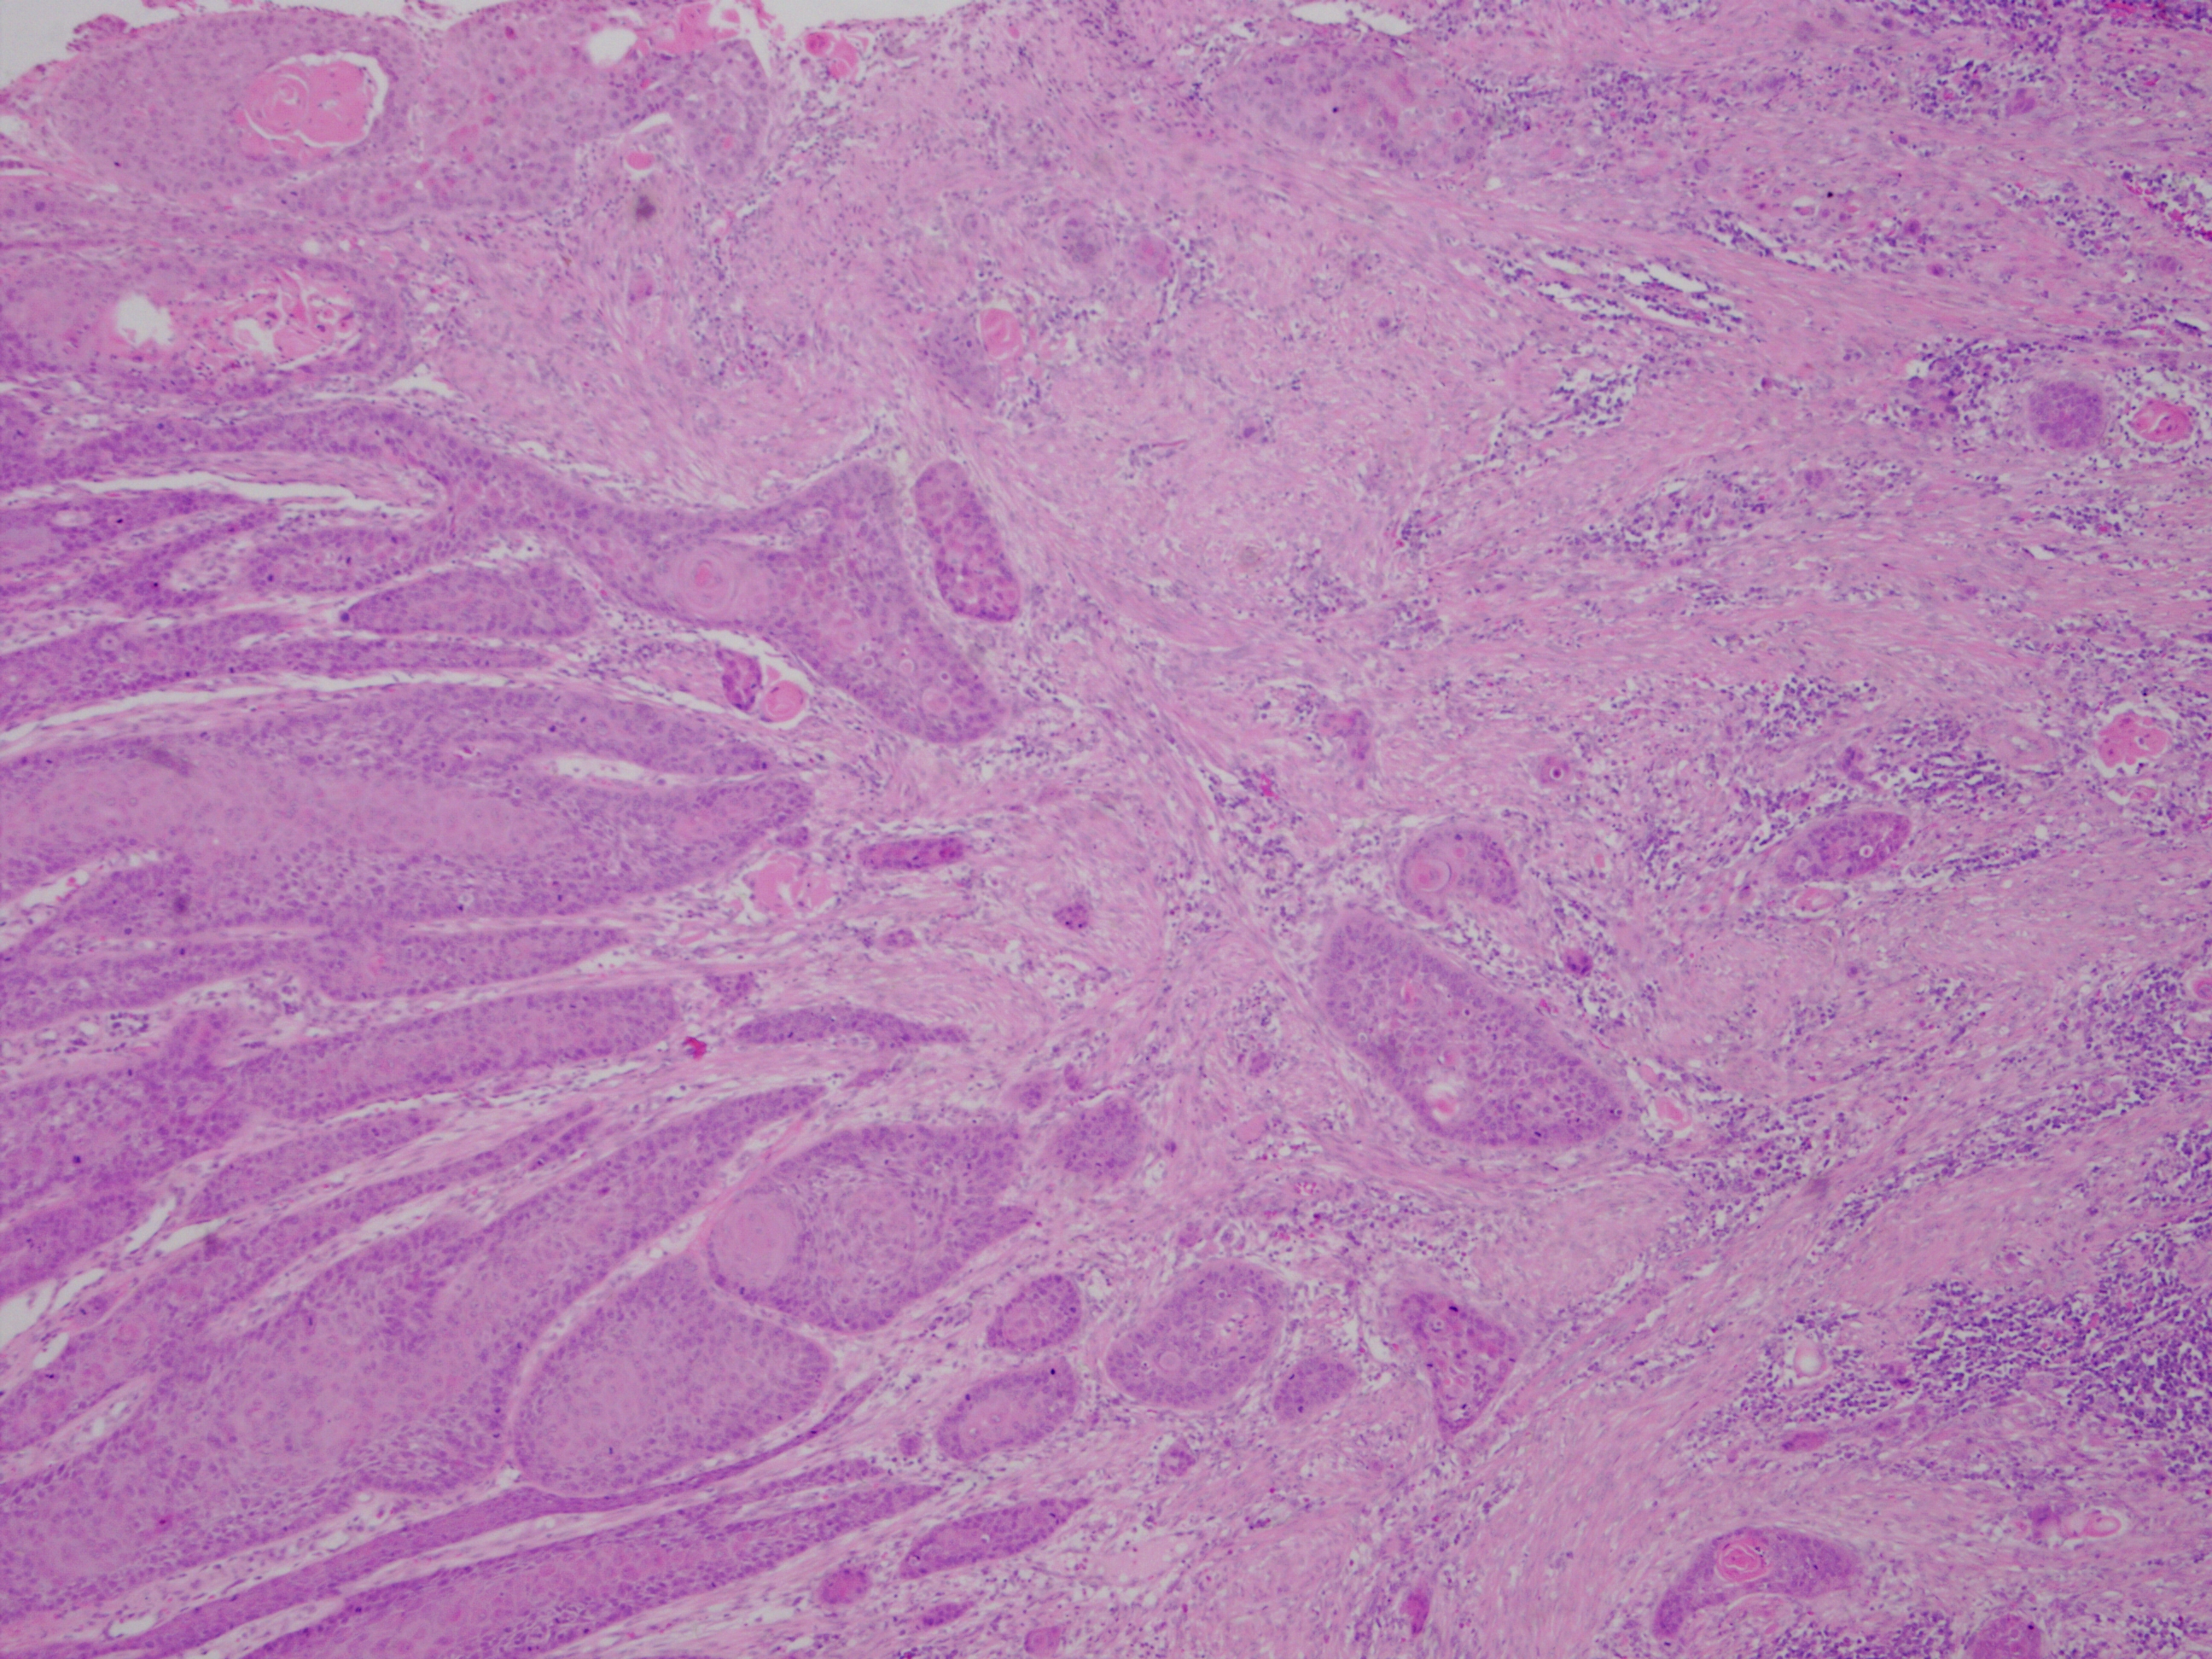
Figure 1. H&E, 4× objective.
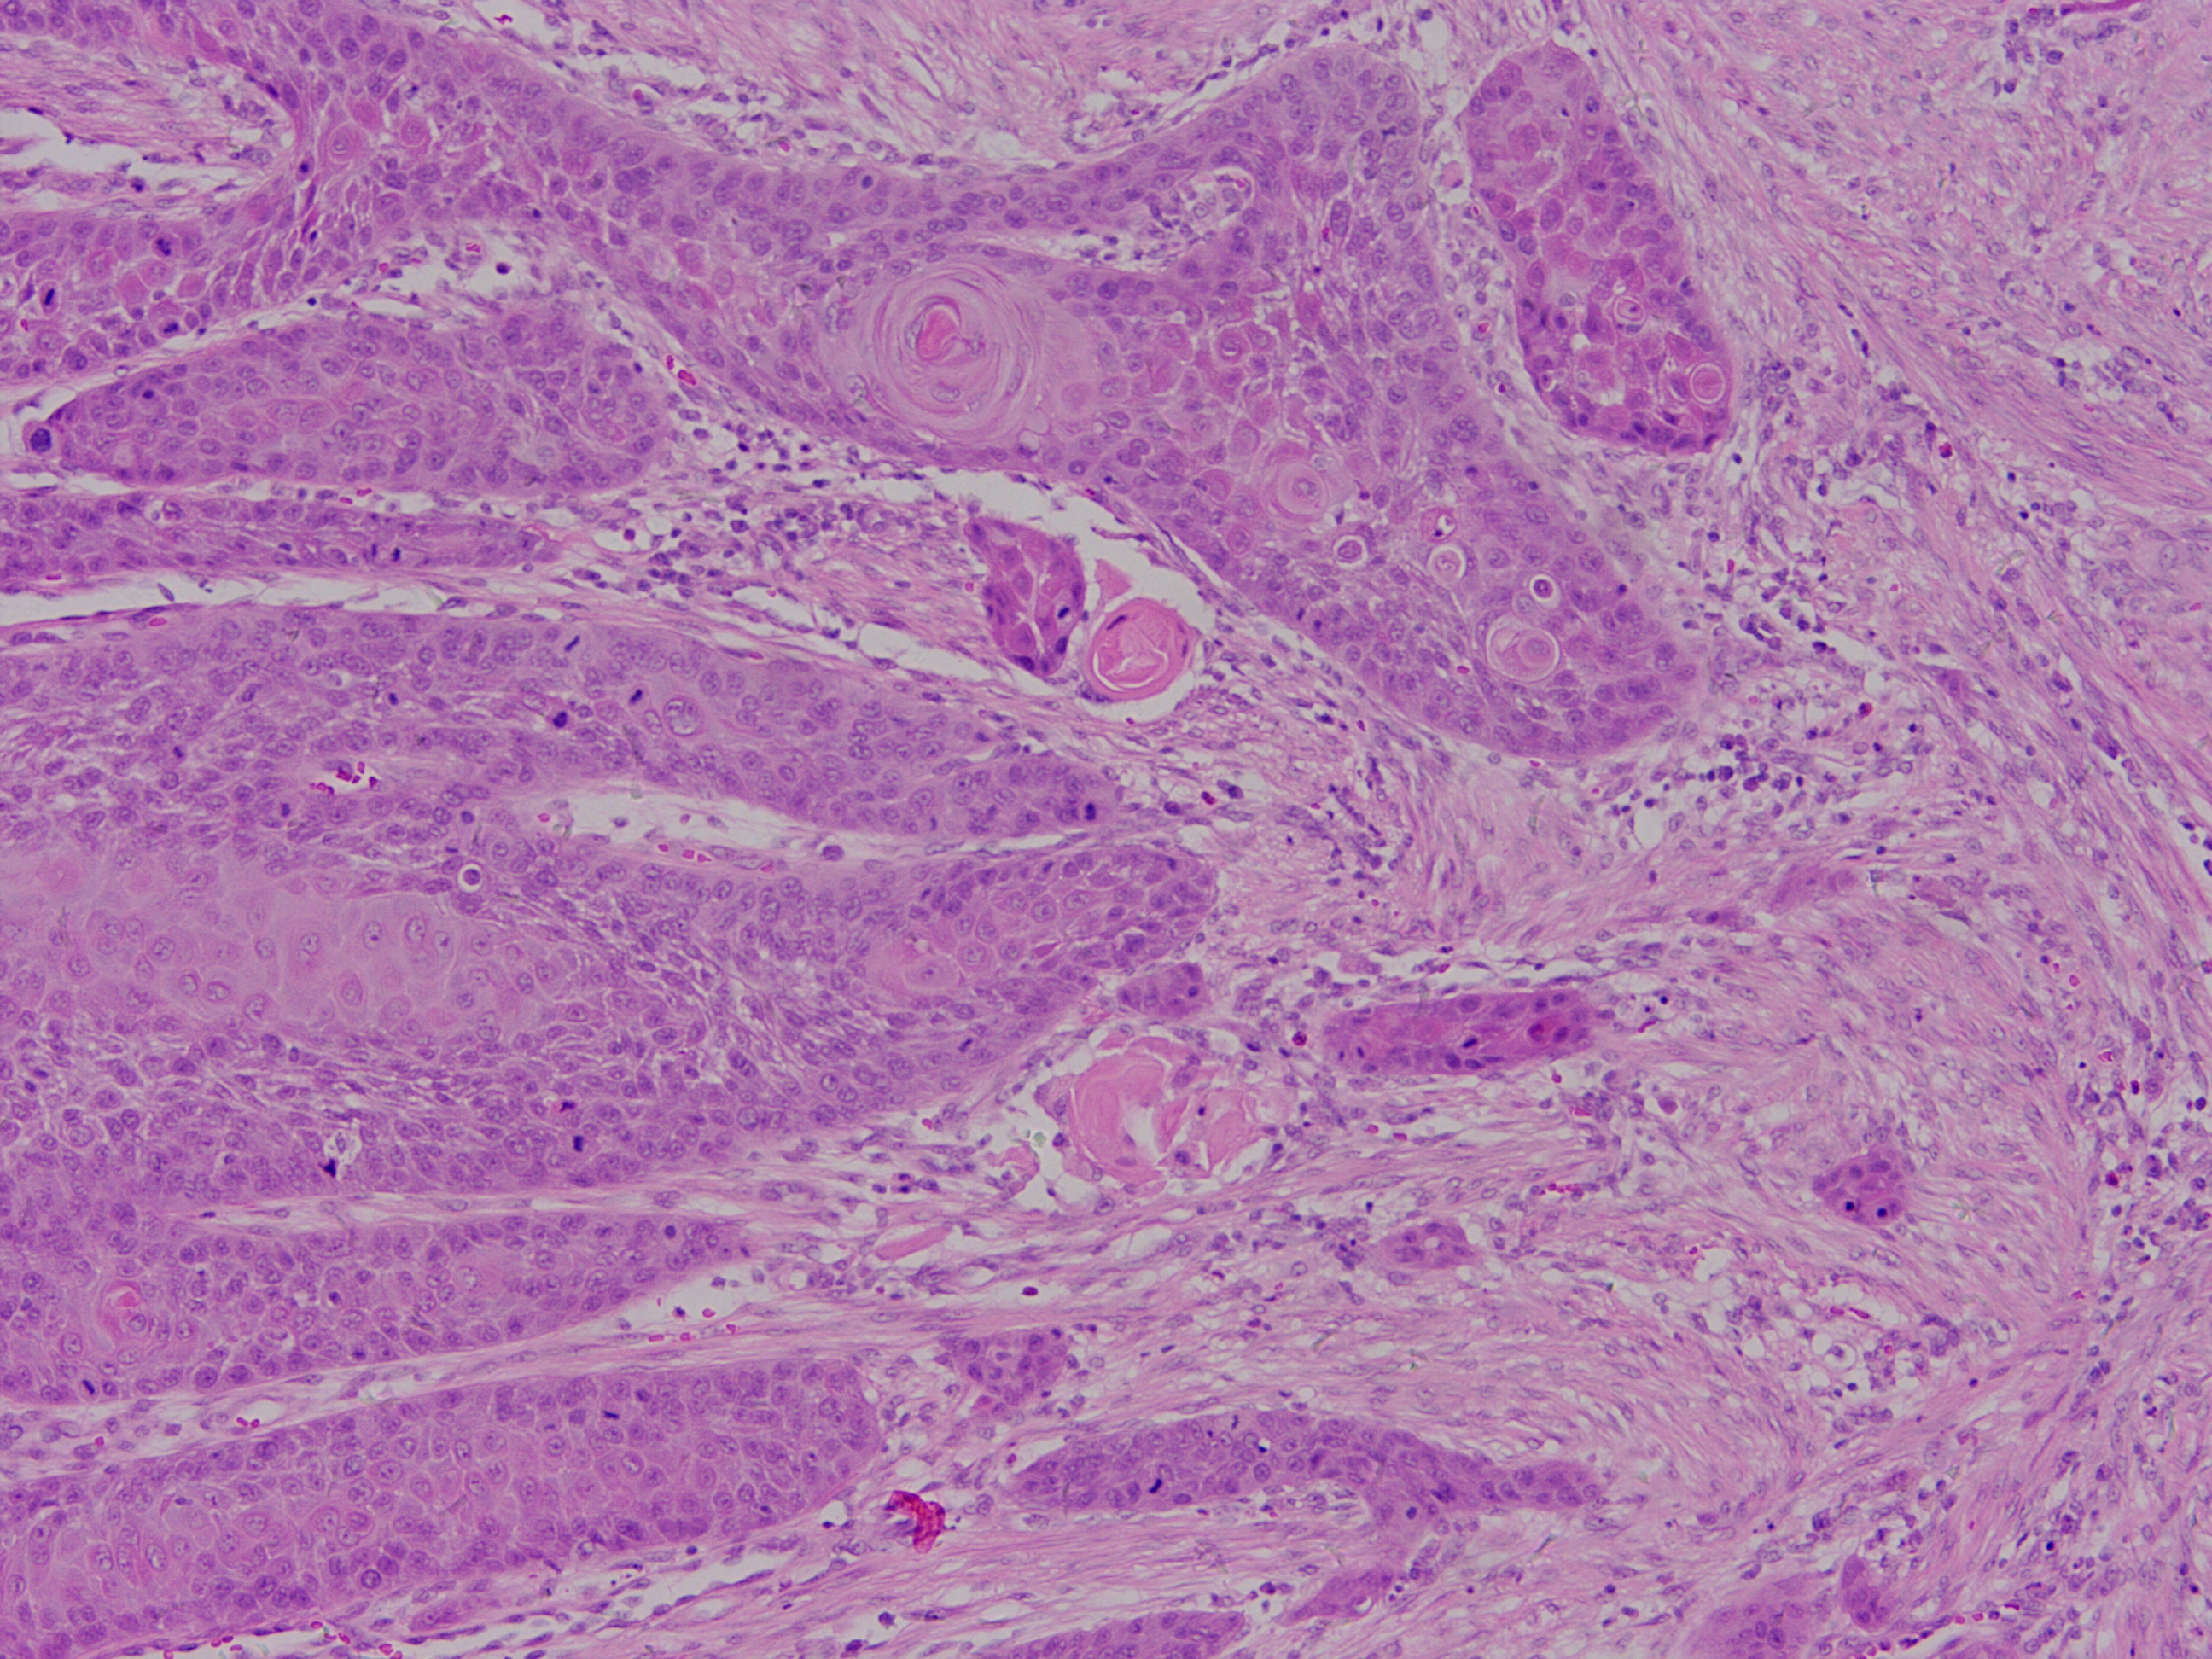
Figure 2. H&E, 10× objective.
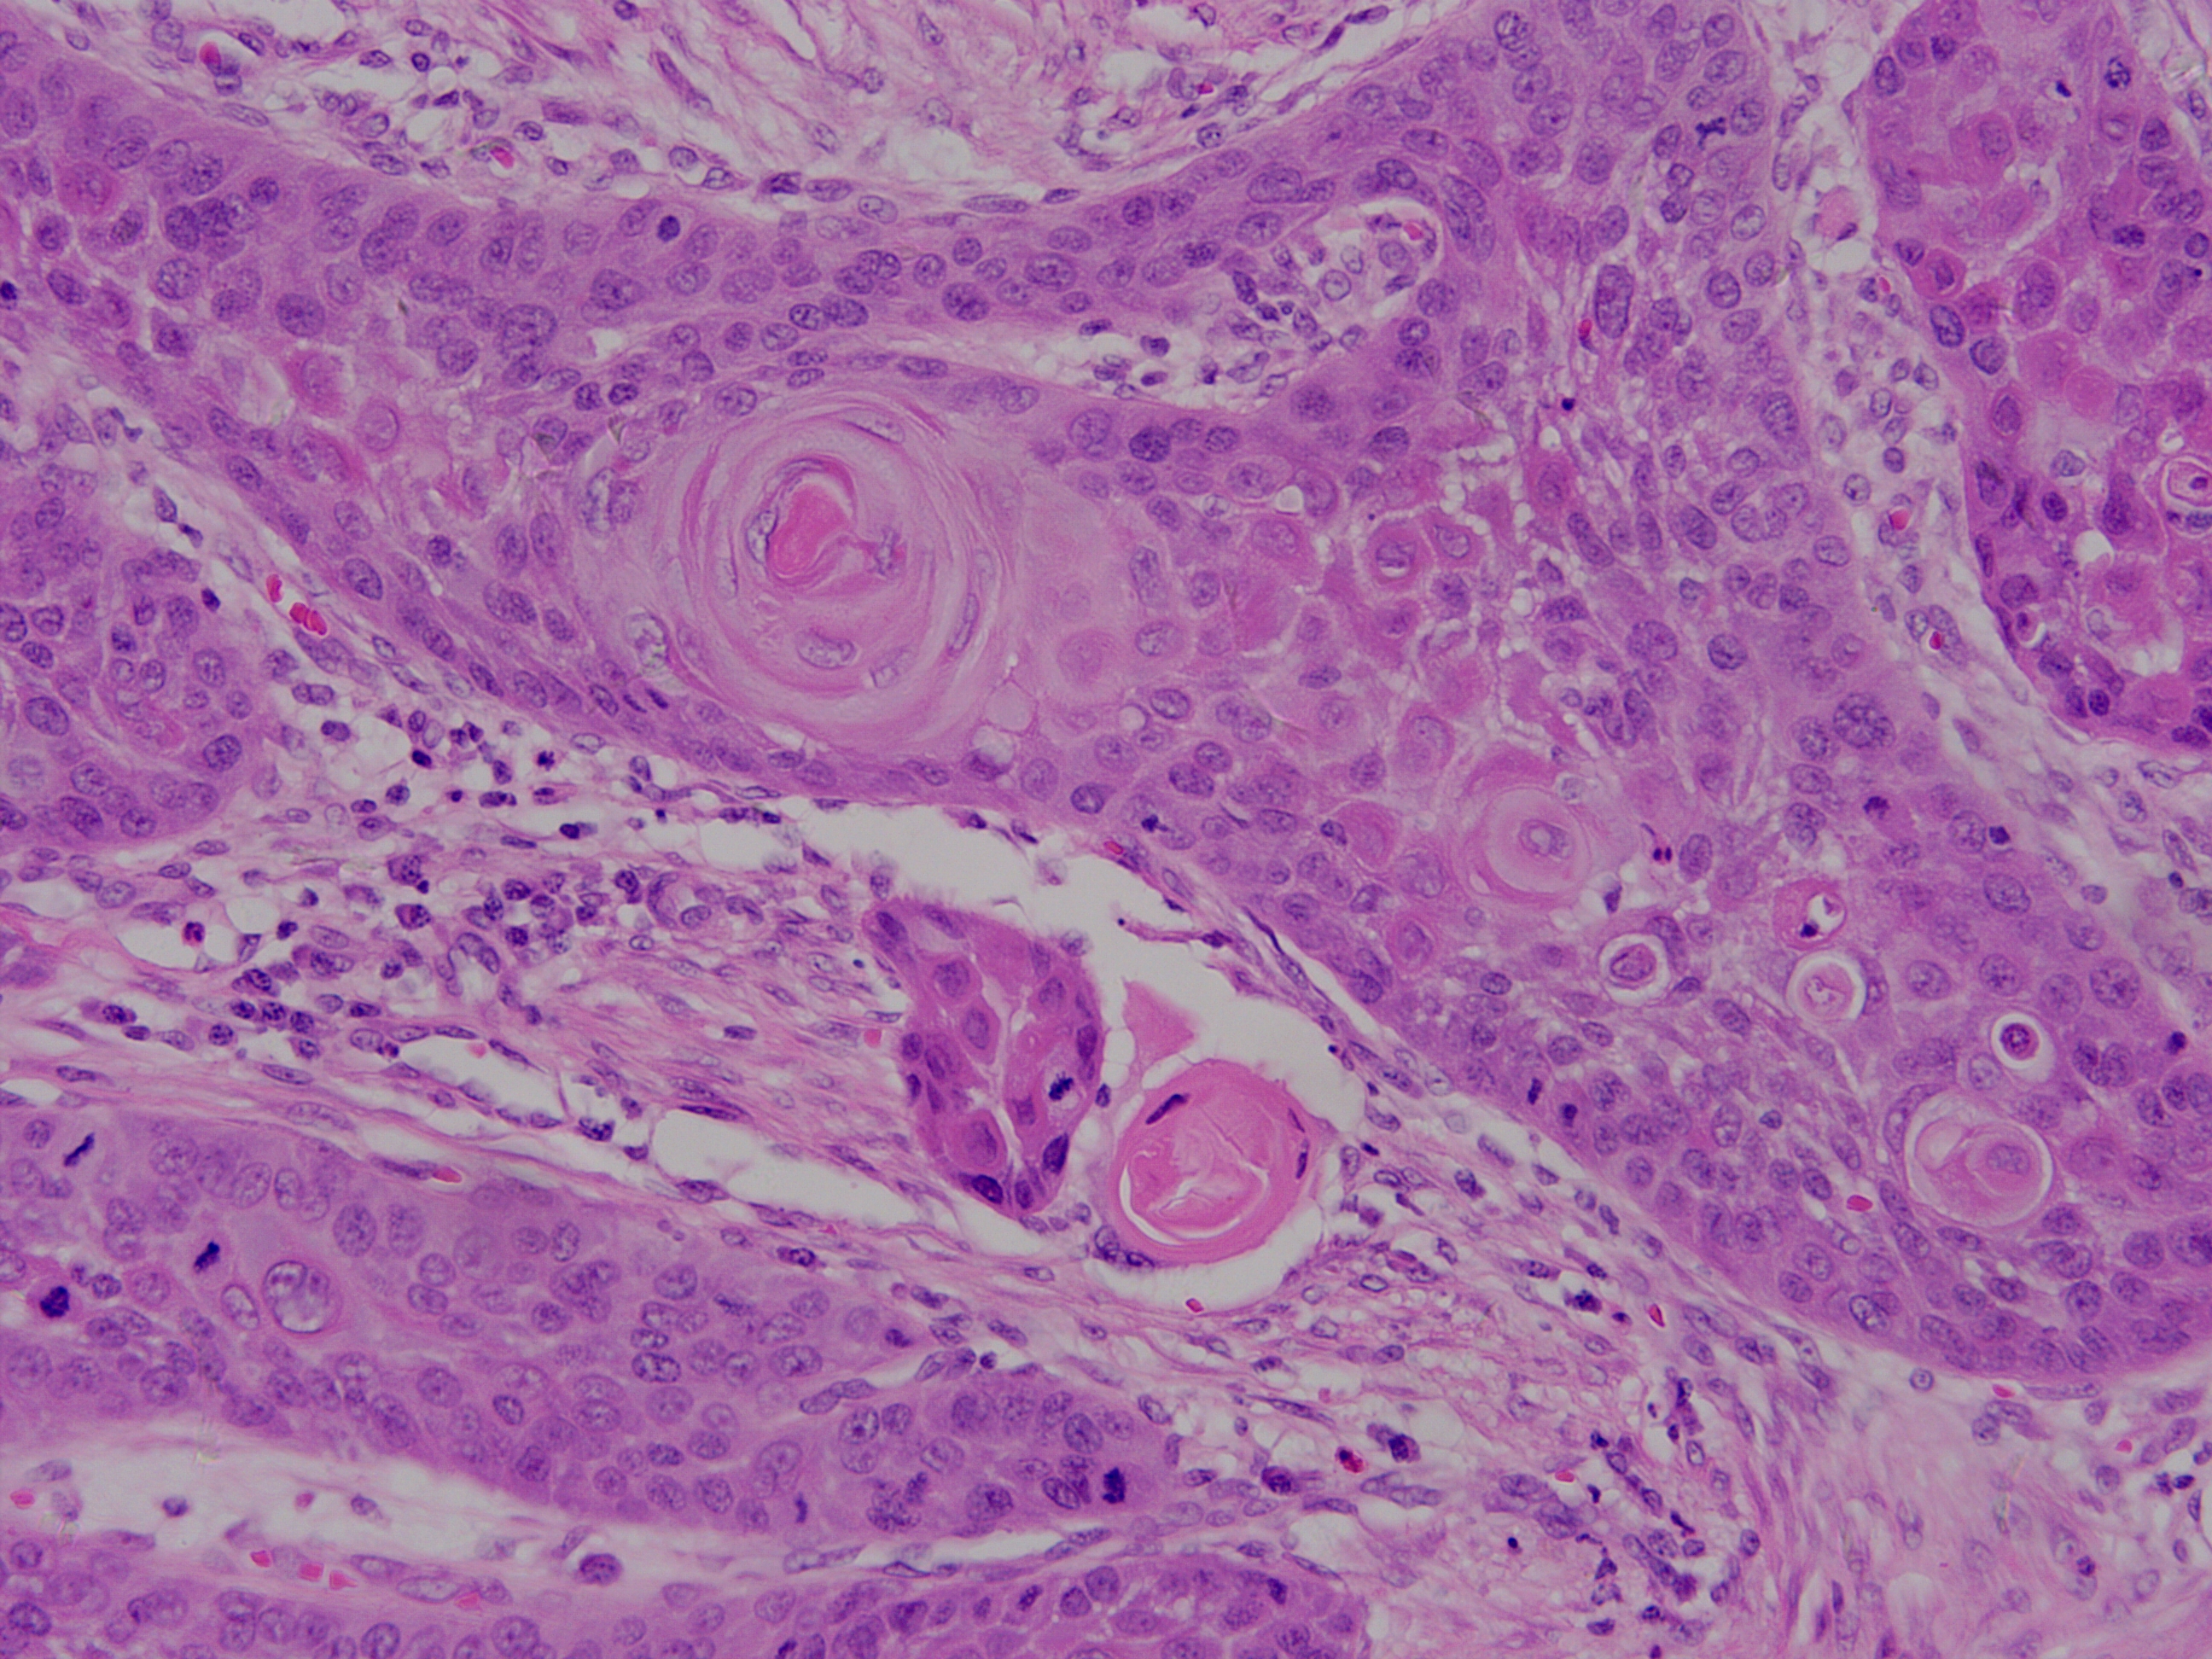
Figure 3. H&E, 20× objective.
Paraffin section from the tongue, H&E: three microscope photos from the central part of the tumor.
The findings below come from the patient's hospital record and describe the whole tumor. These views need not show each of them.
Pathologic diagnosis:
Moderately differentiated oral squamous cell carcinoma.
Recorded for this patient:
No evidence of perineural invasion, vascular invasion or metastasis to head and neck lymph nodes is recorded. The record gives the surgical margin as negative.